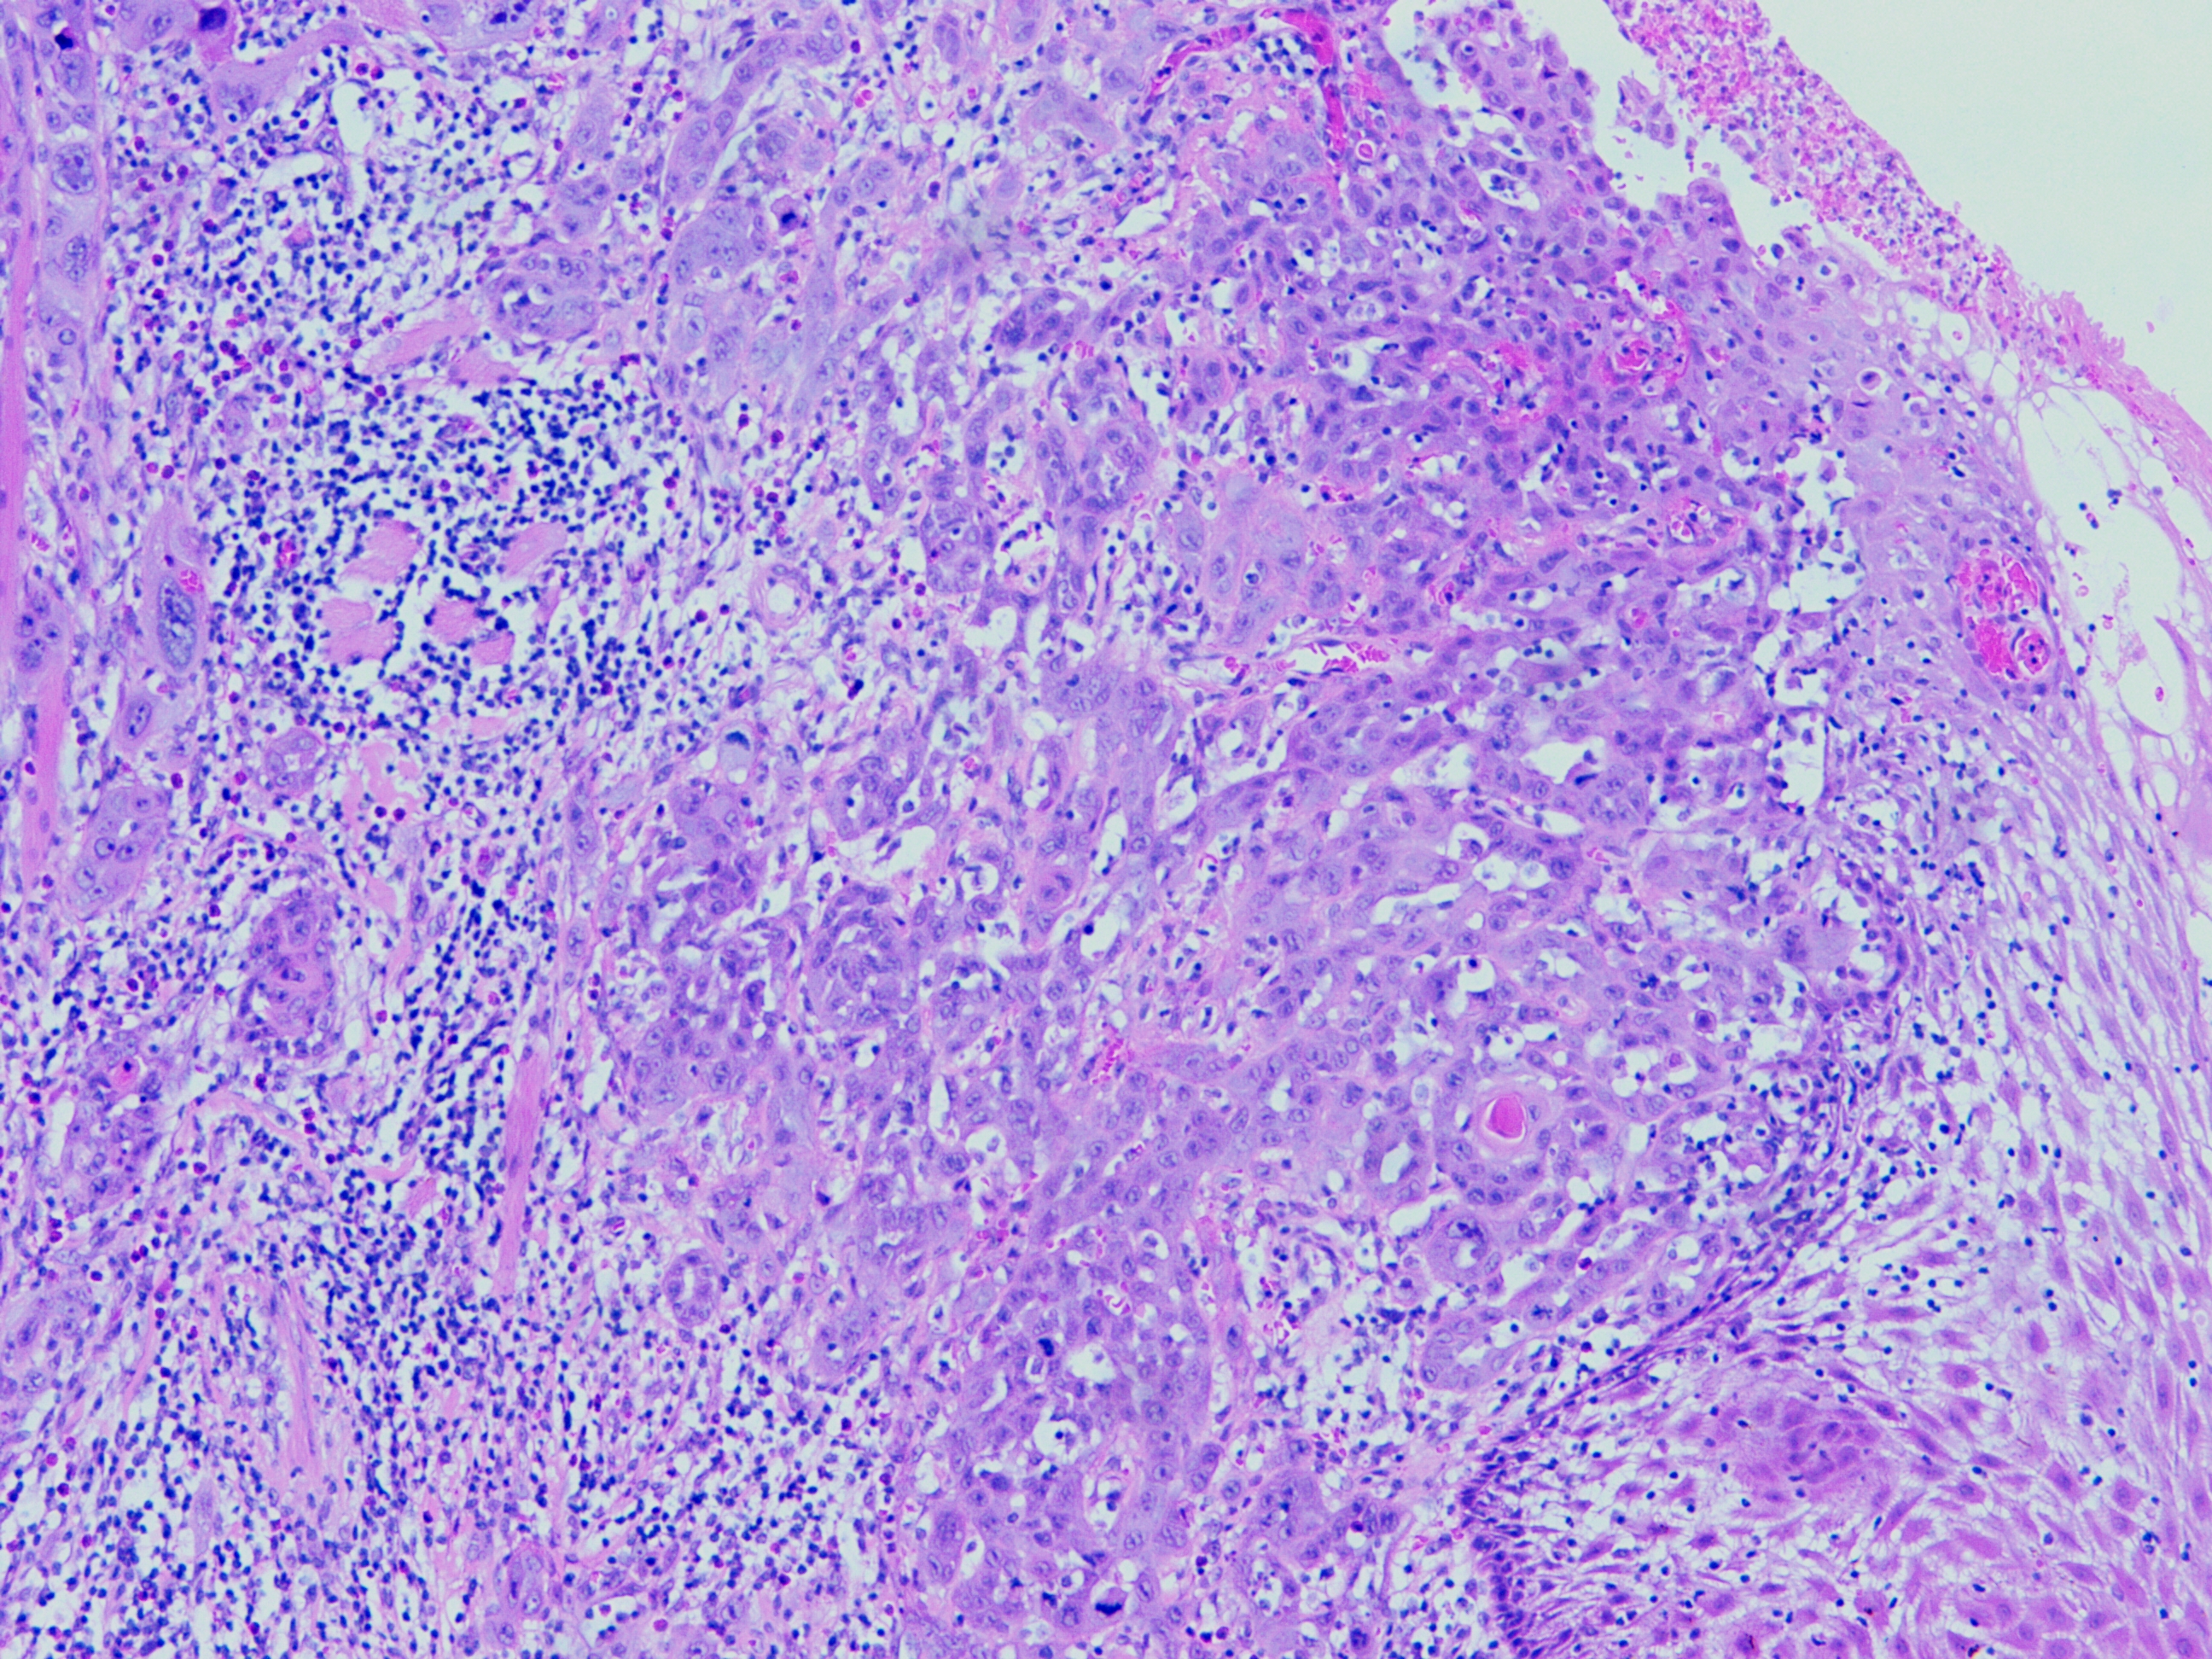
View 1: total magnification 100×.
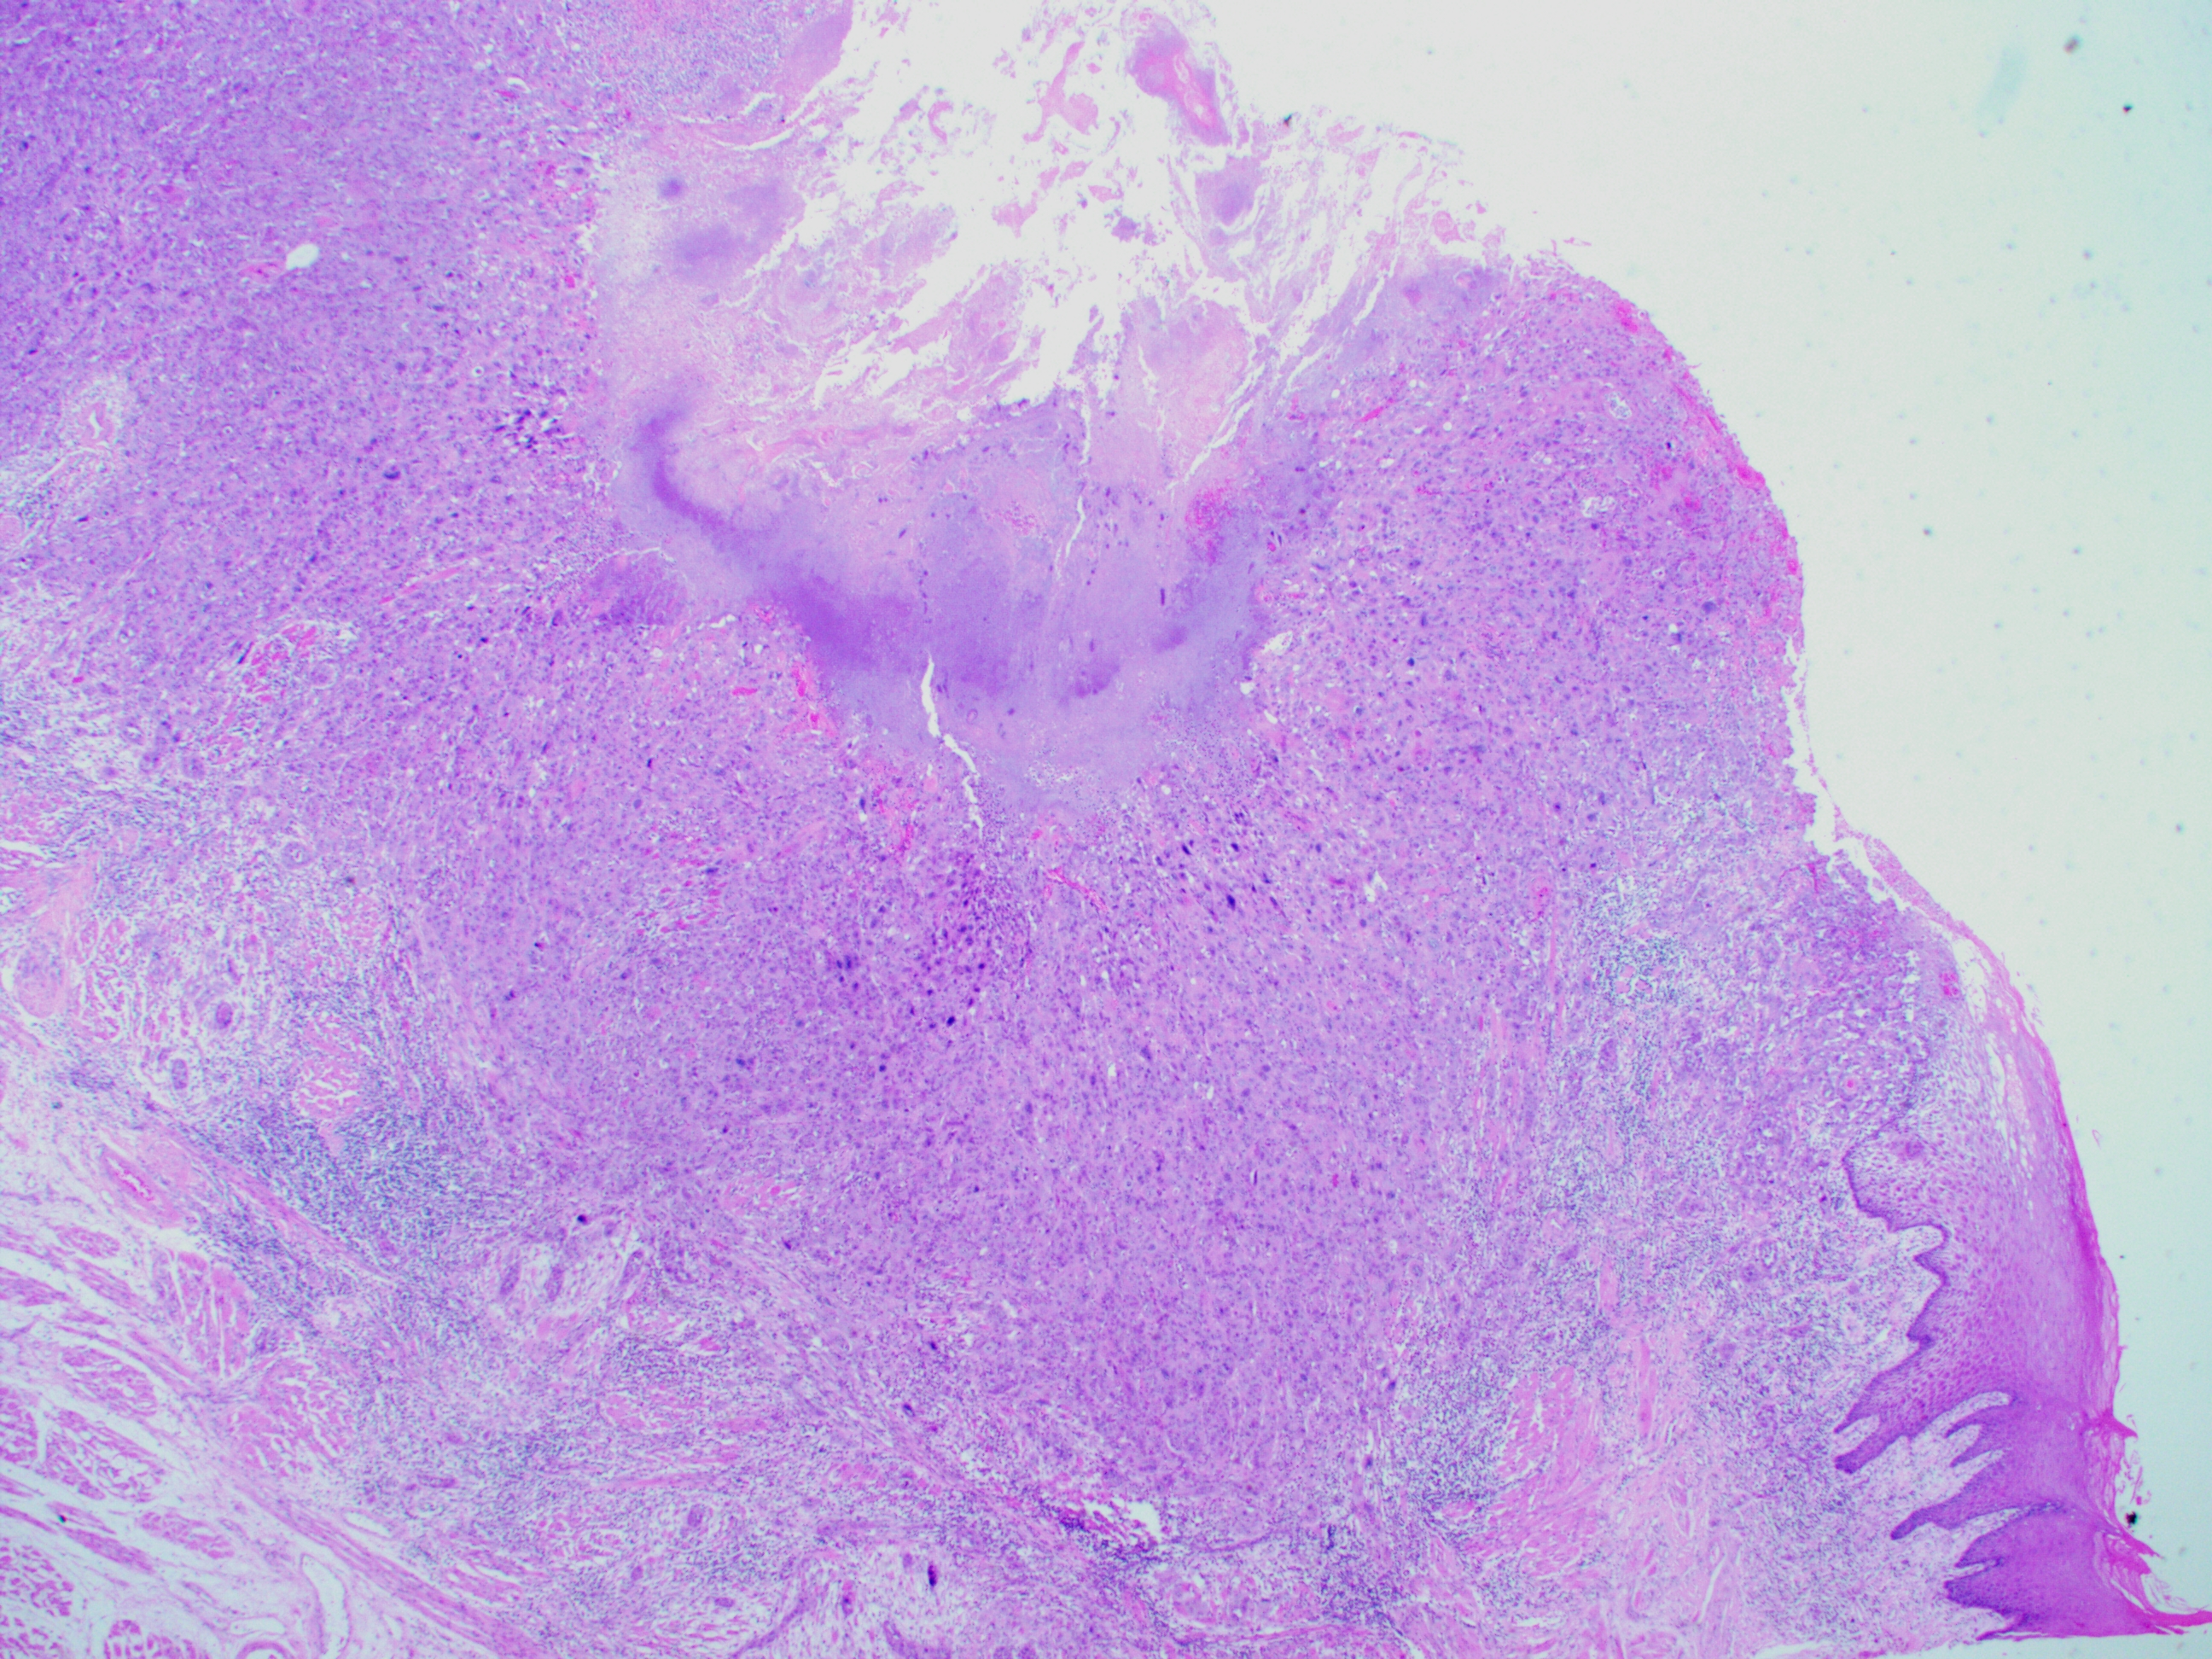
View 2: total magnification 20×.
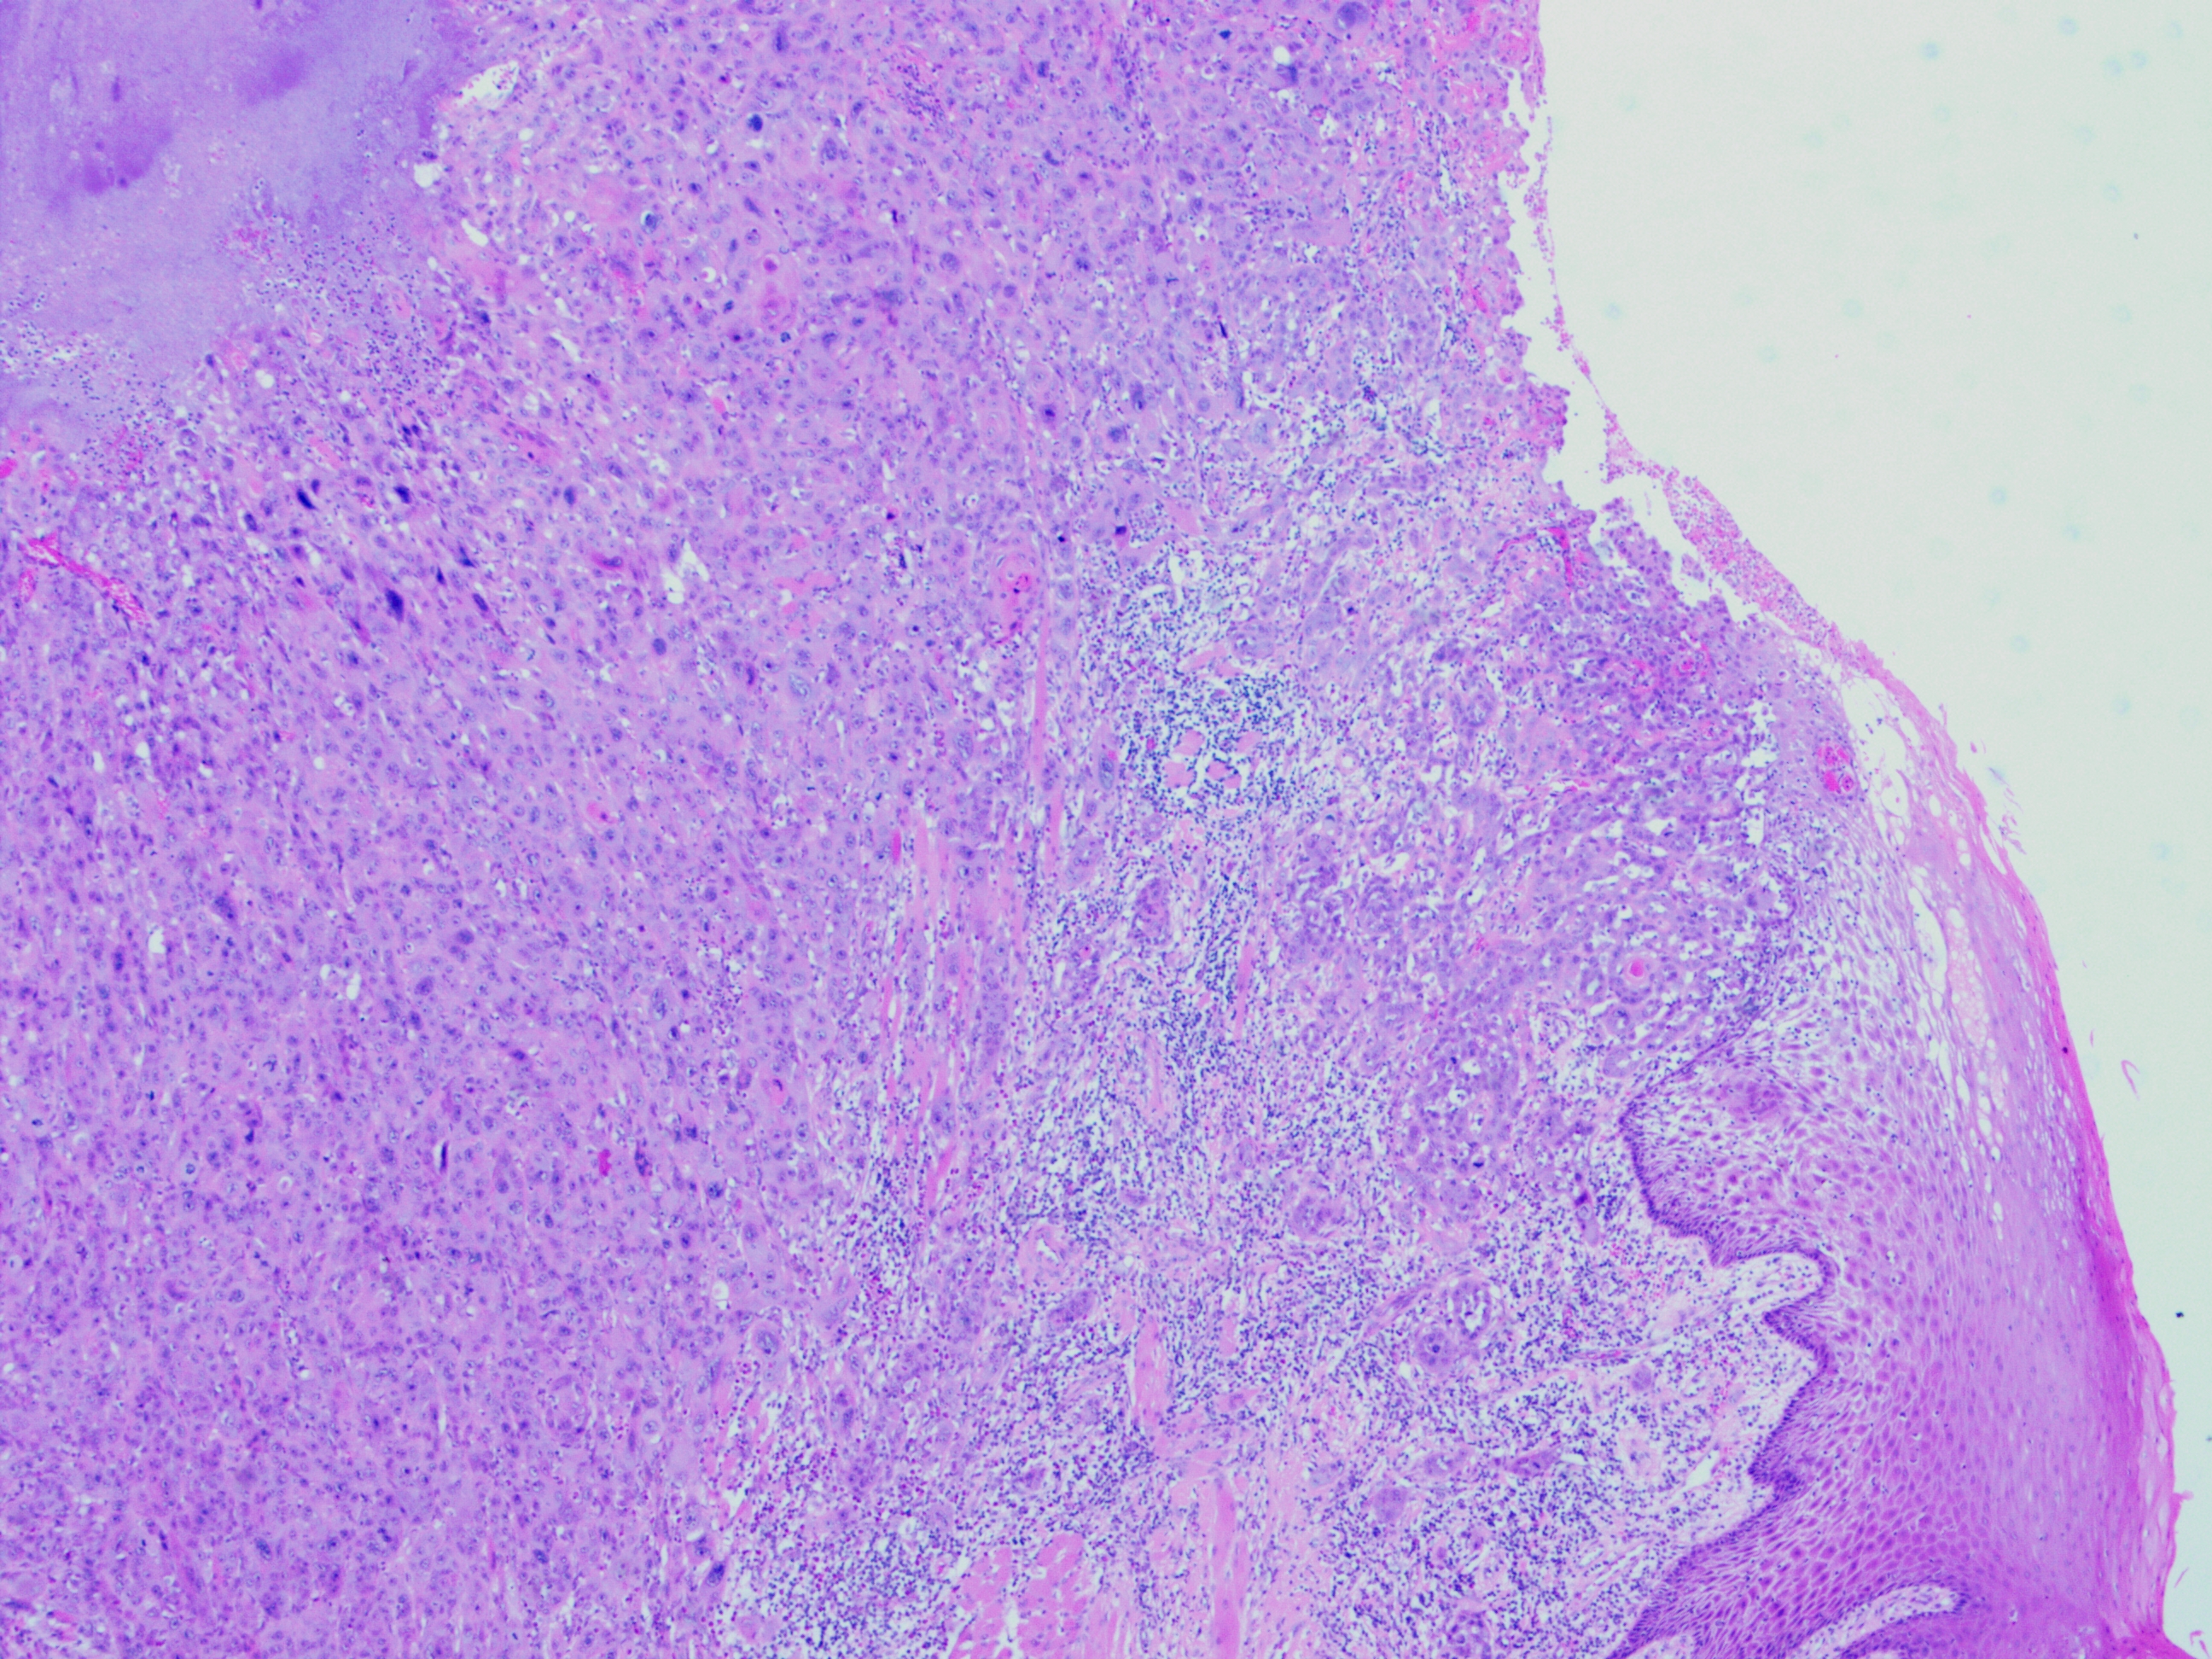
View 3: total magnification 40×.
H&E-stained tissue from a patient who had surgery for a lesion of the tongue. The photos show the lesion.
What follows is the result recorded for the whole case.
{
  "diagnosis": "squamous cell carcinoma",
  "differentiation": "poorly differentiated"
}